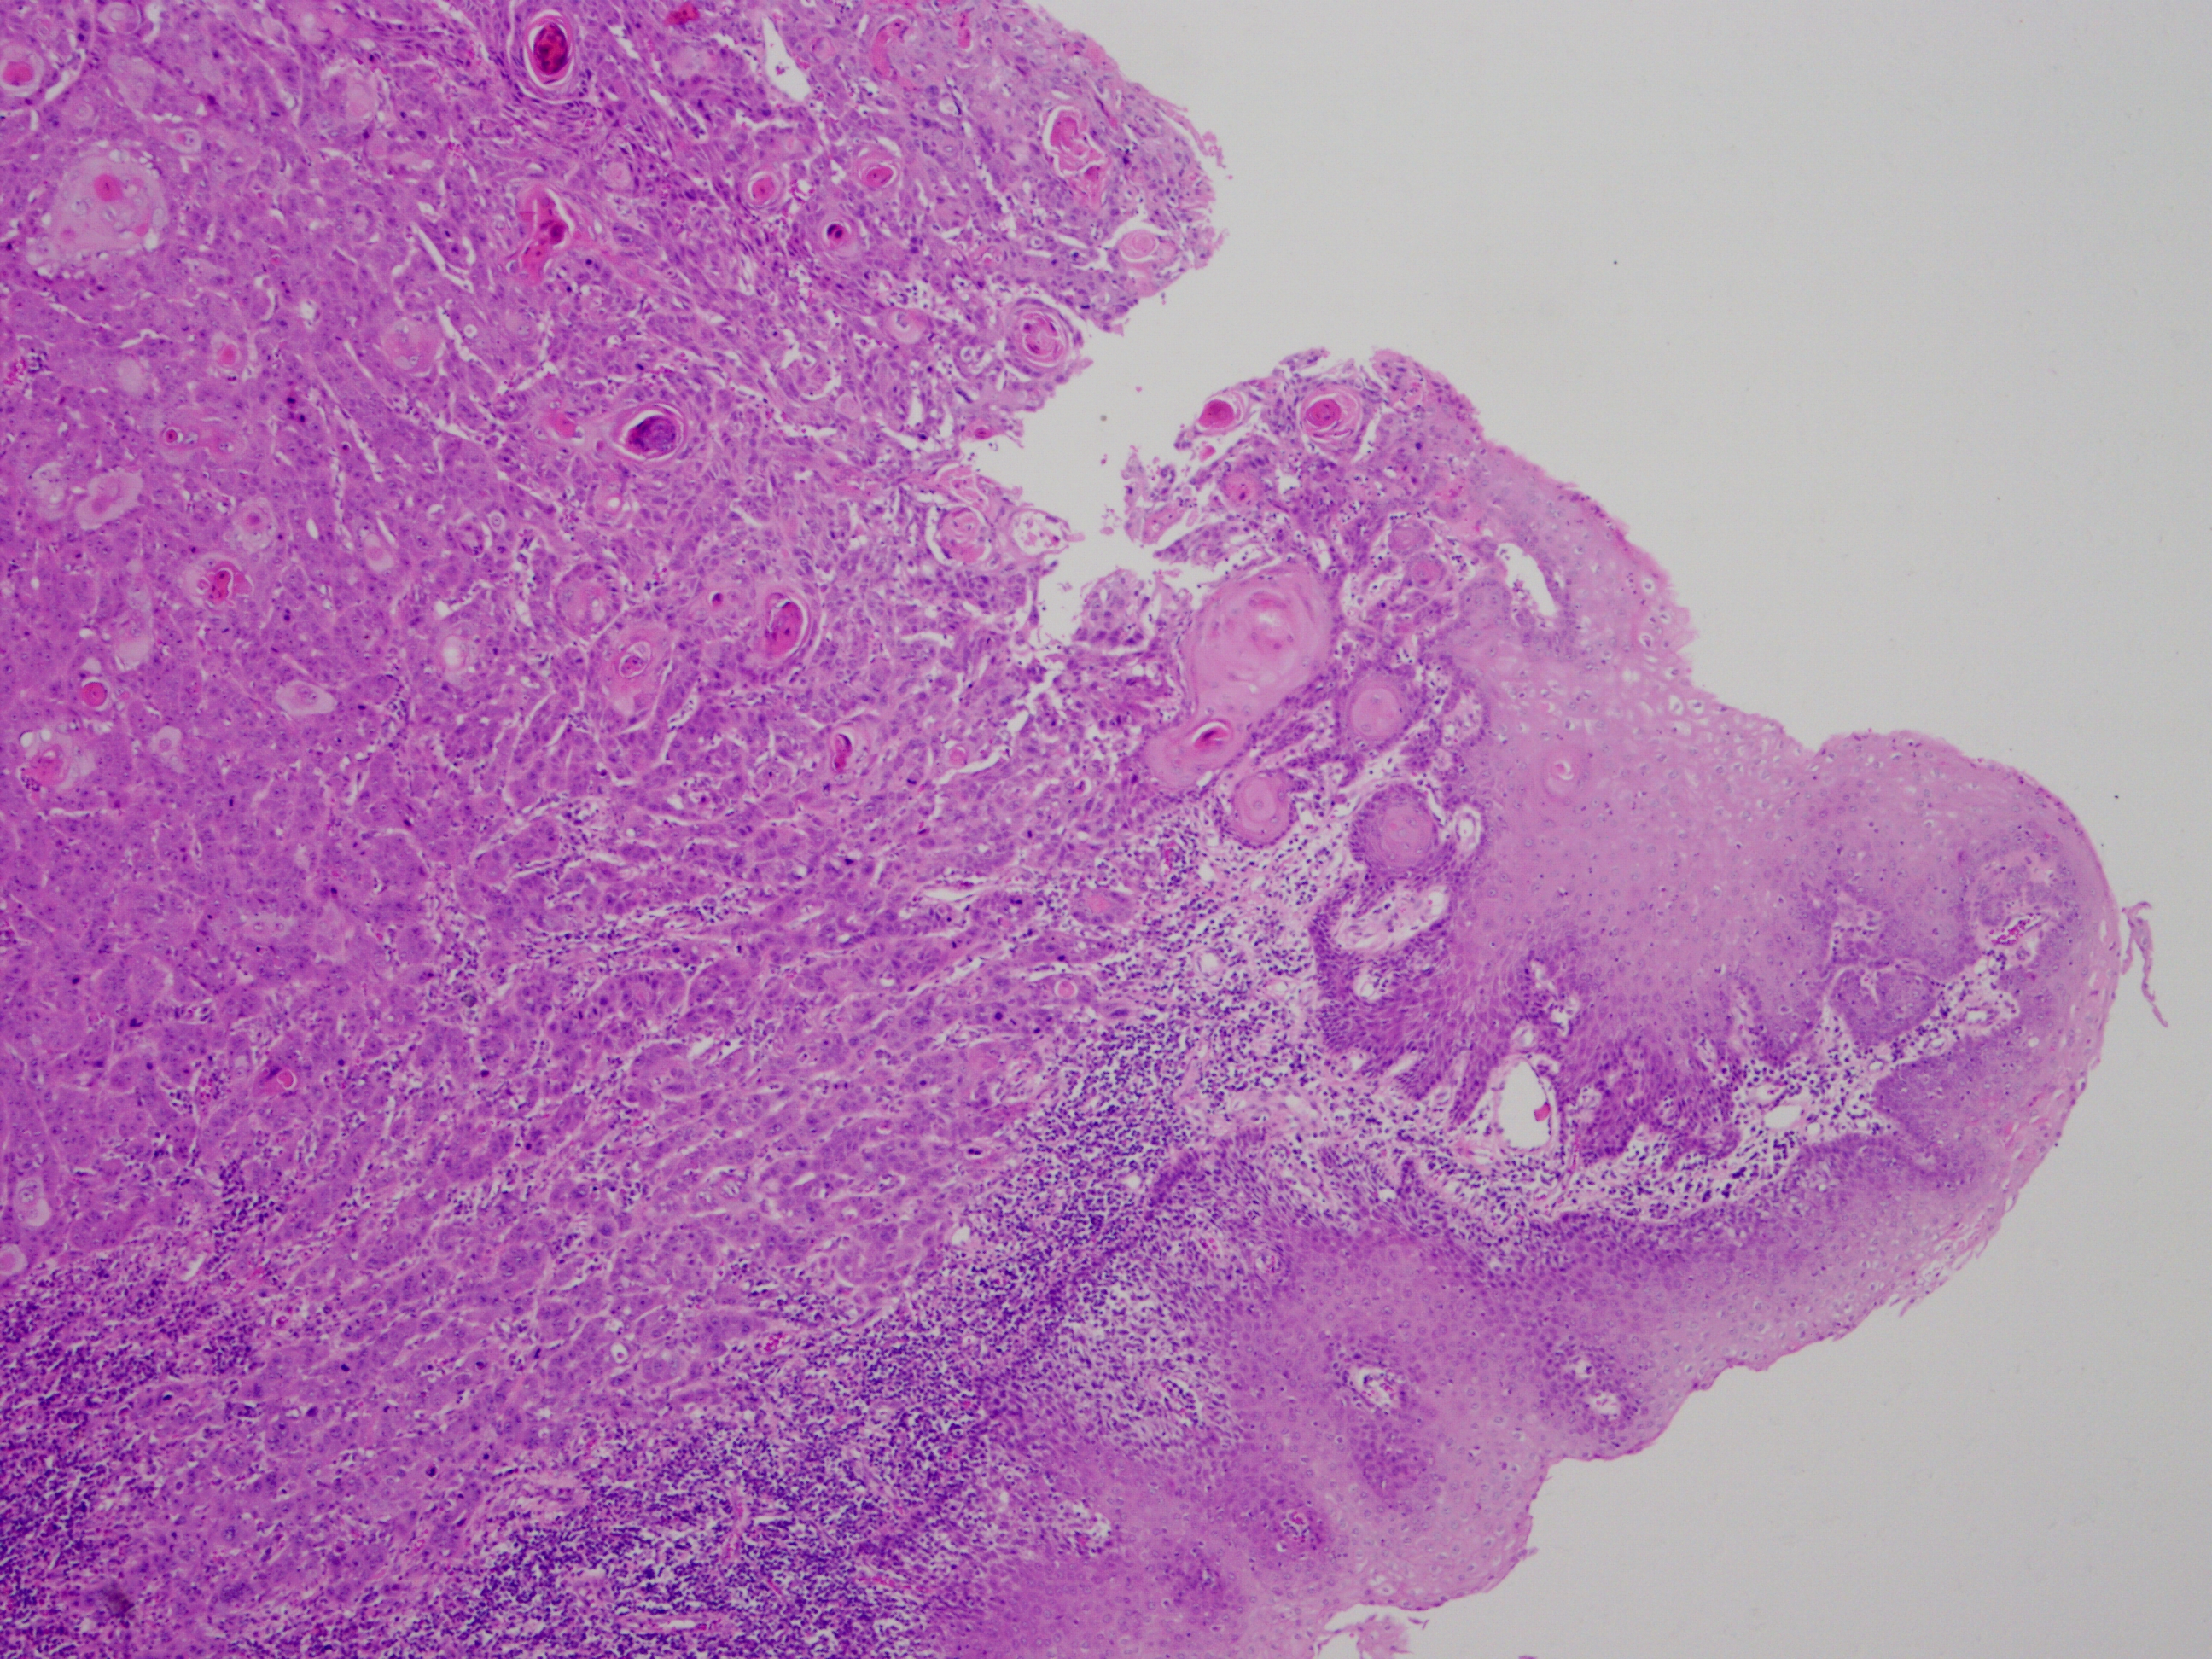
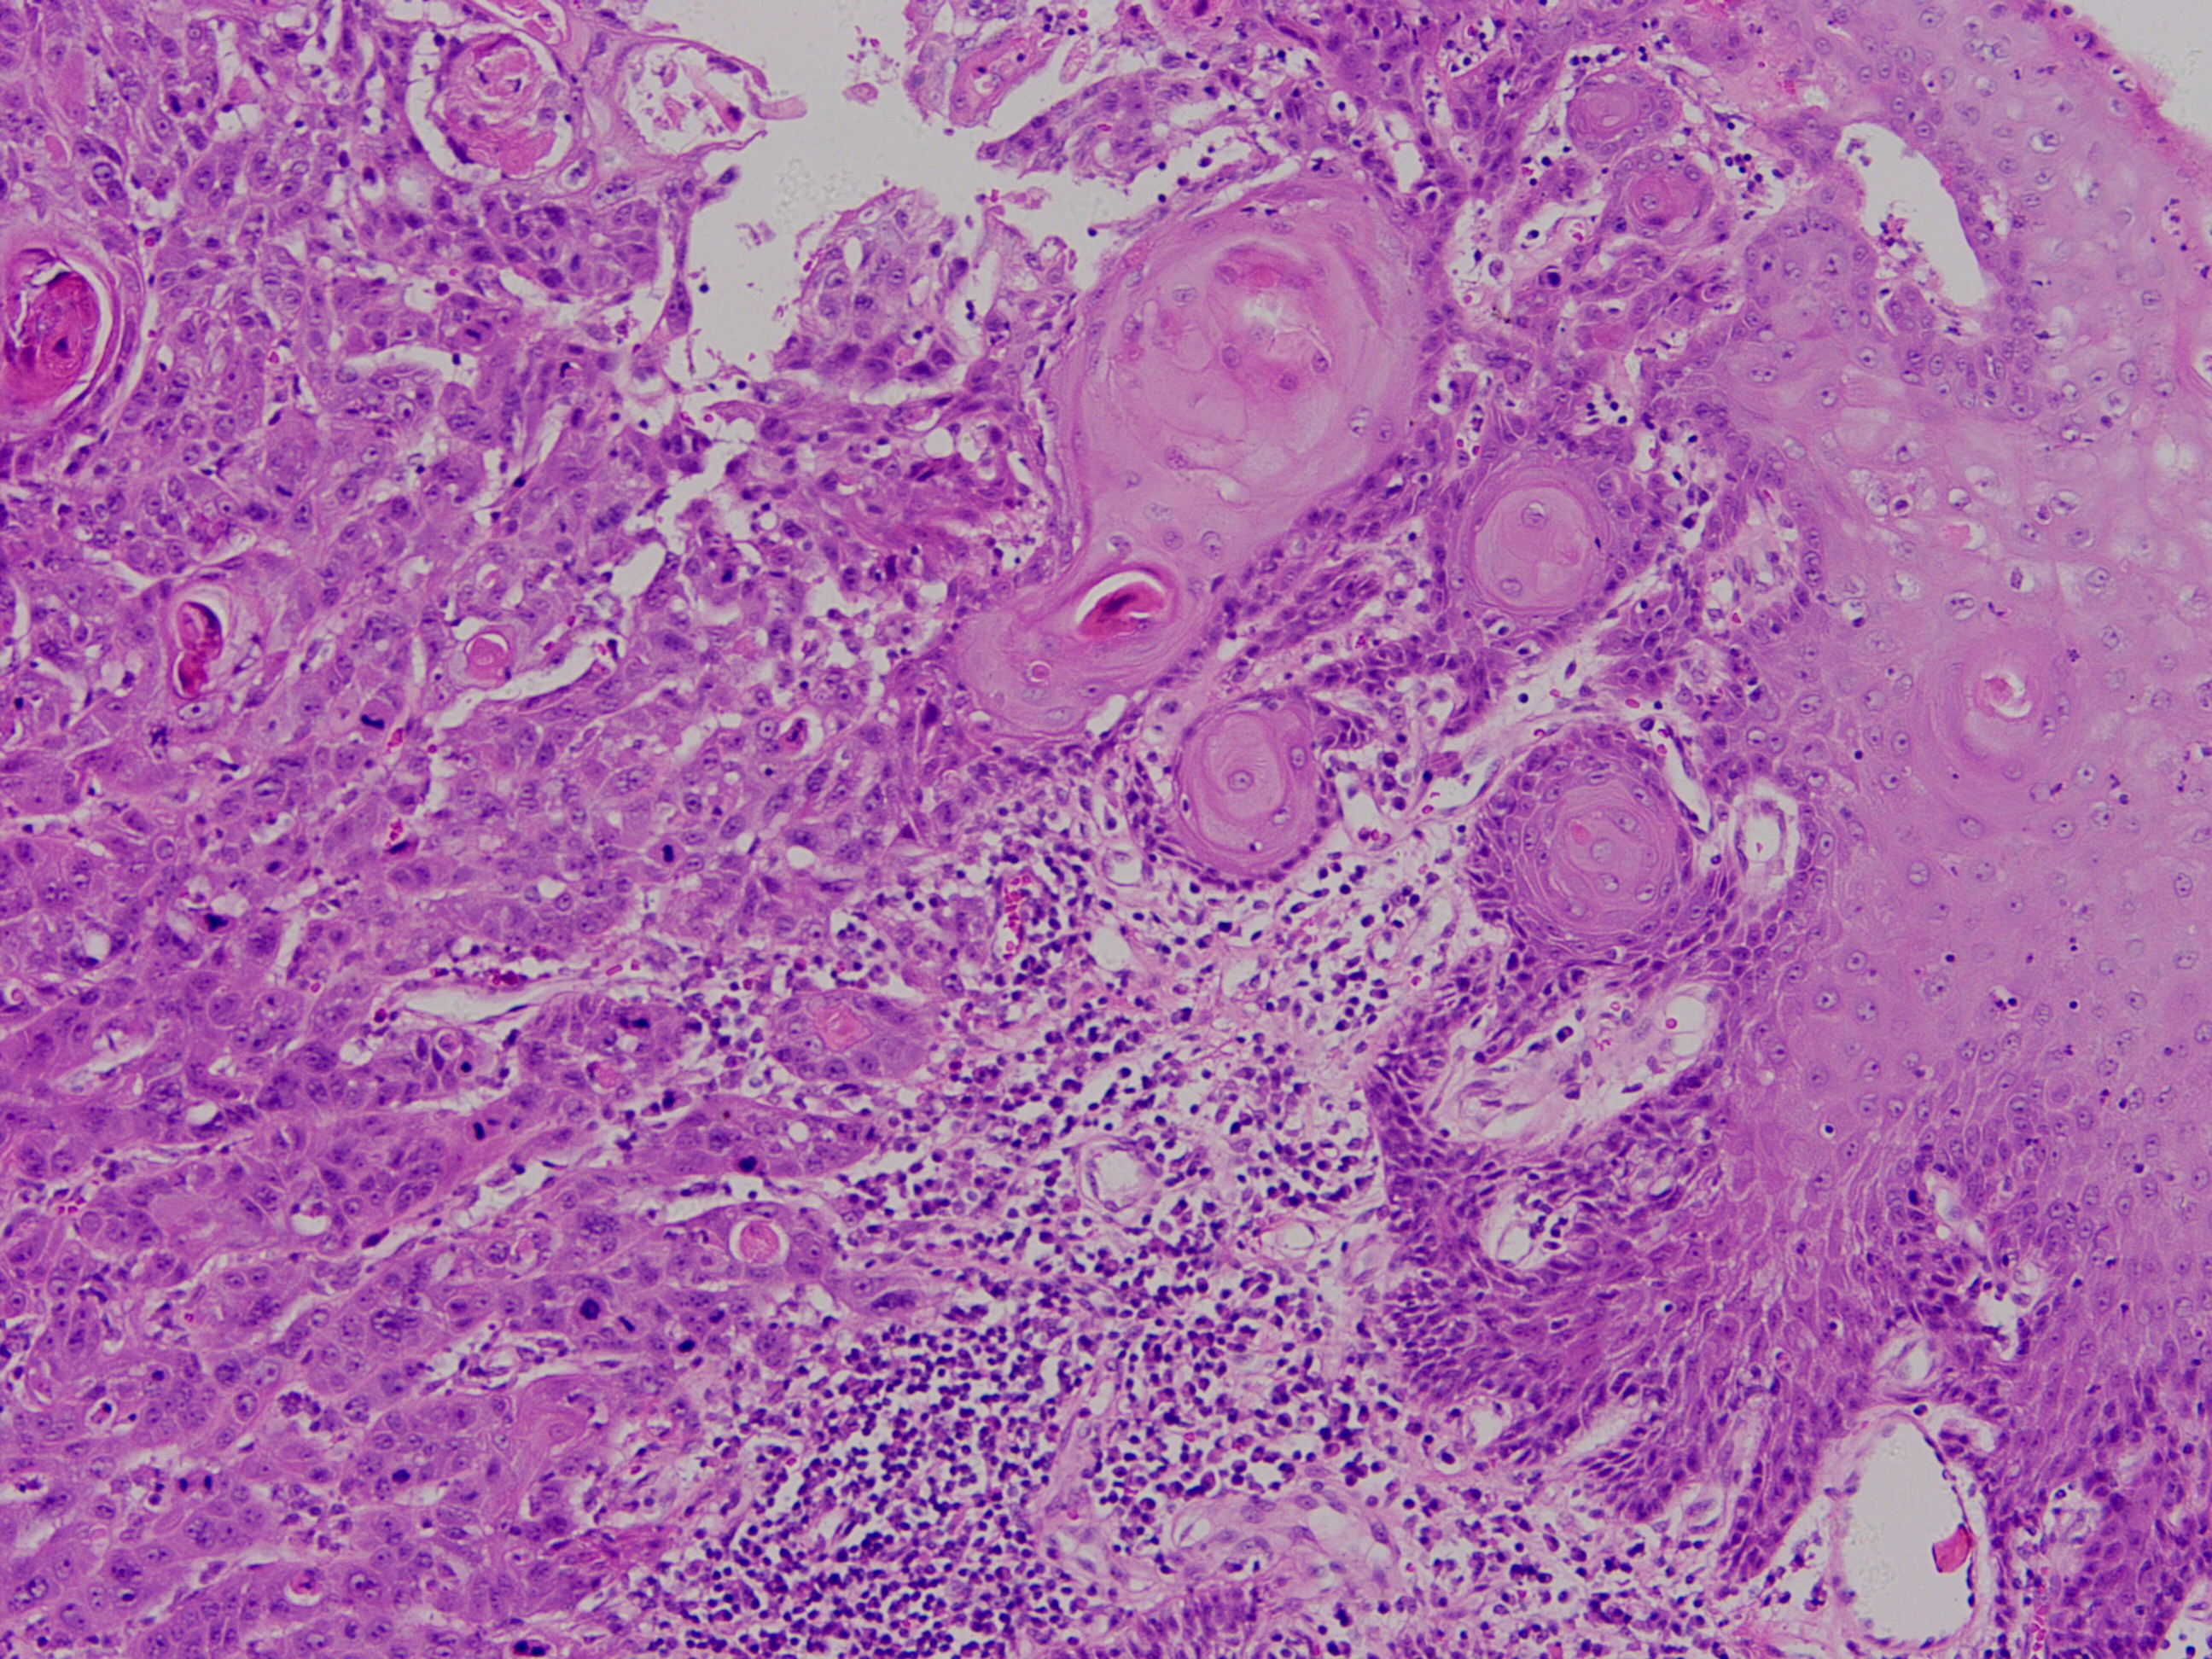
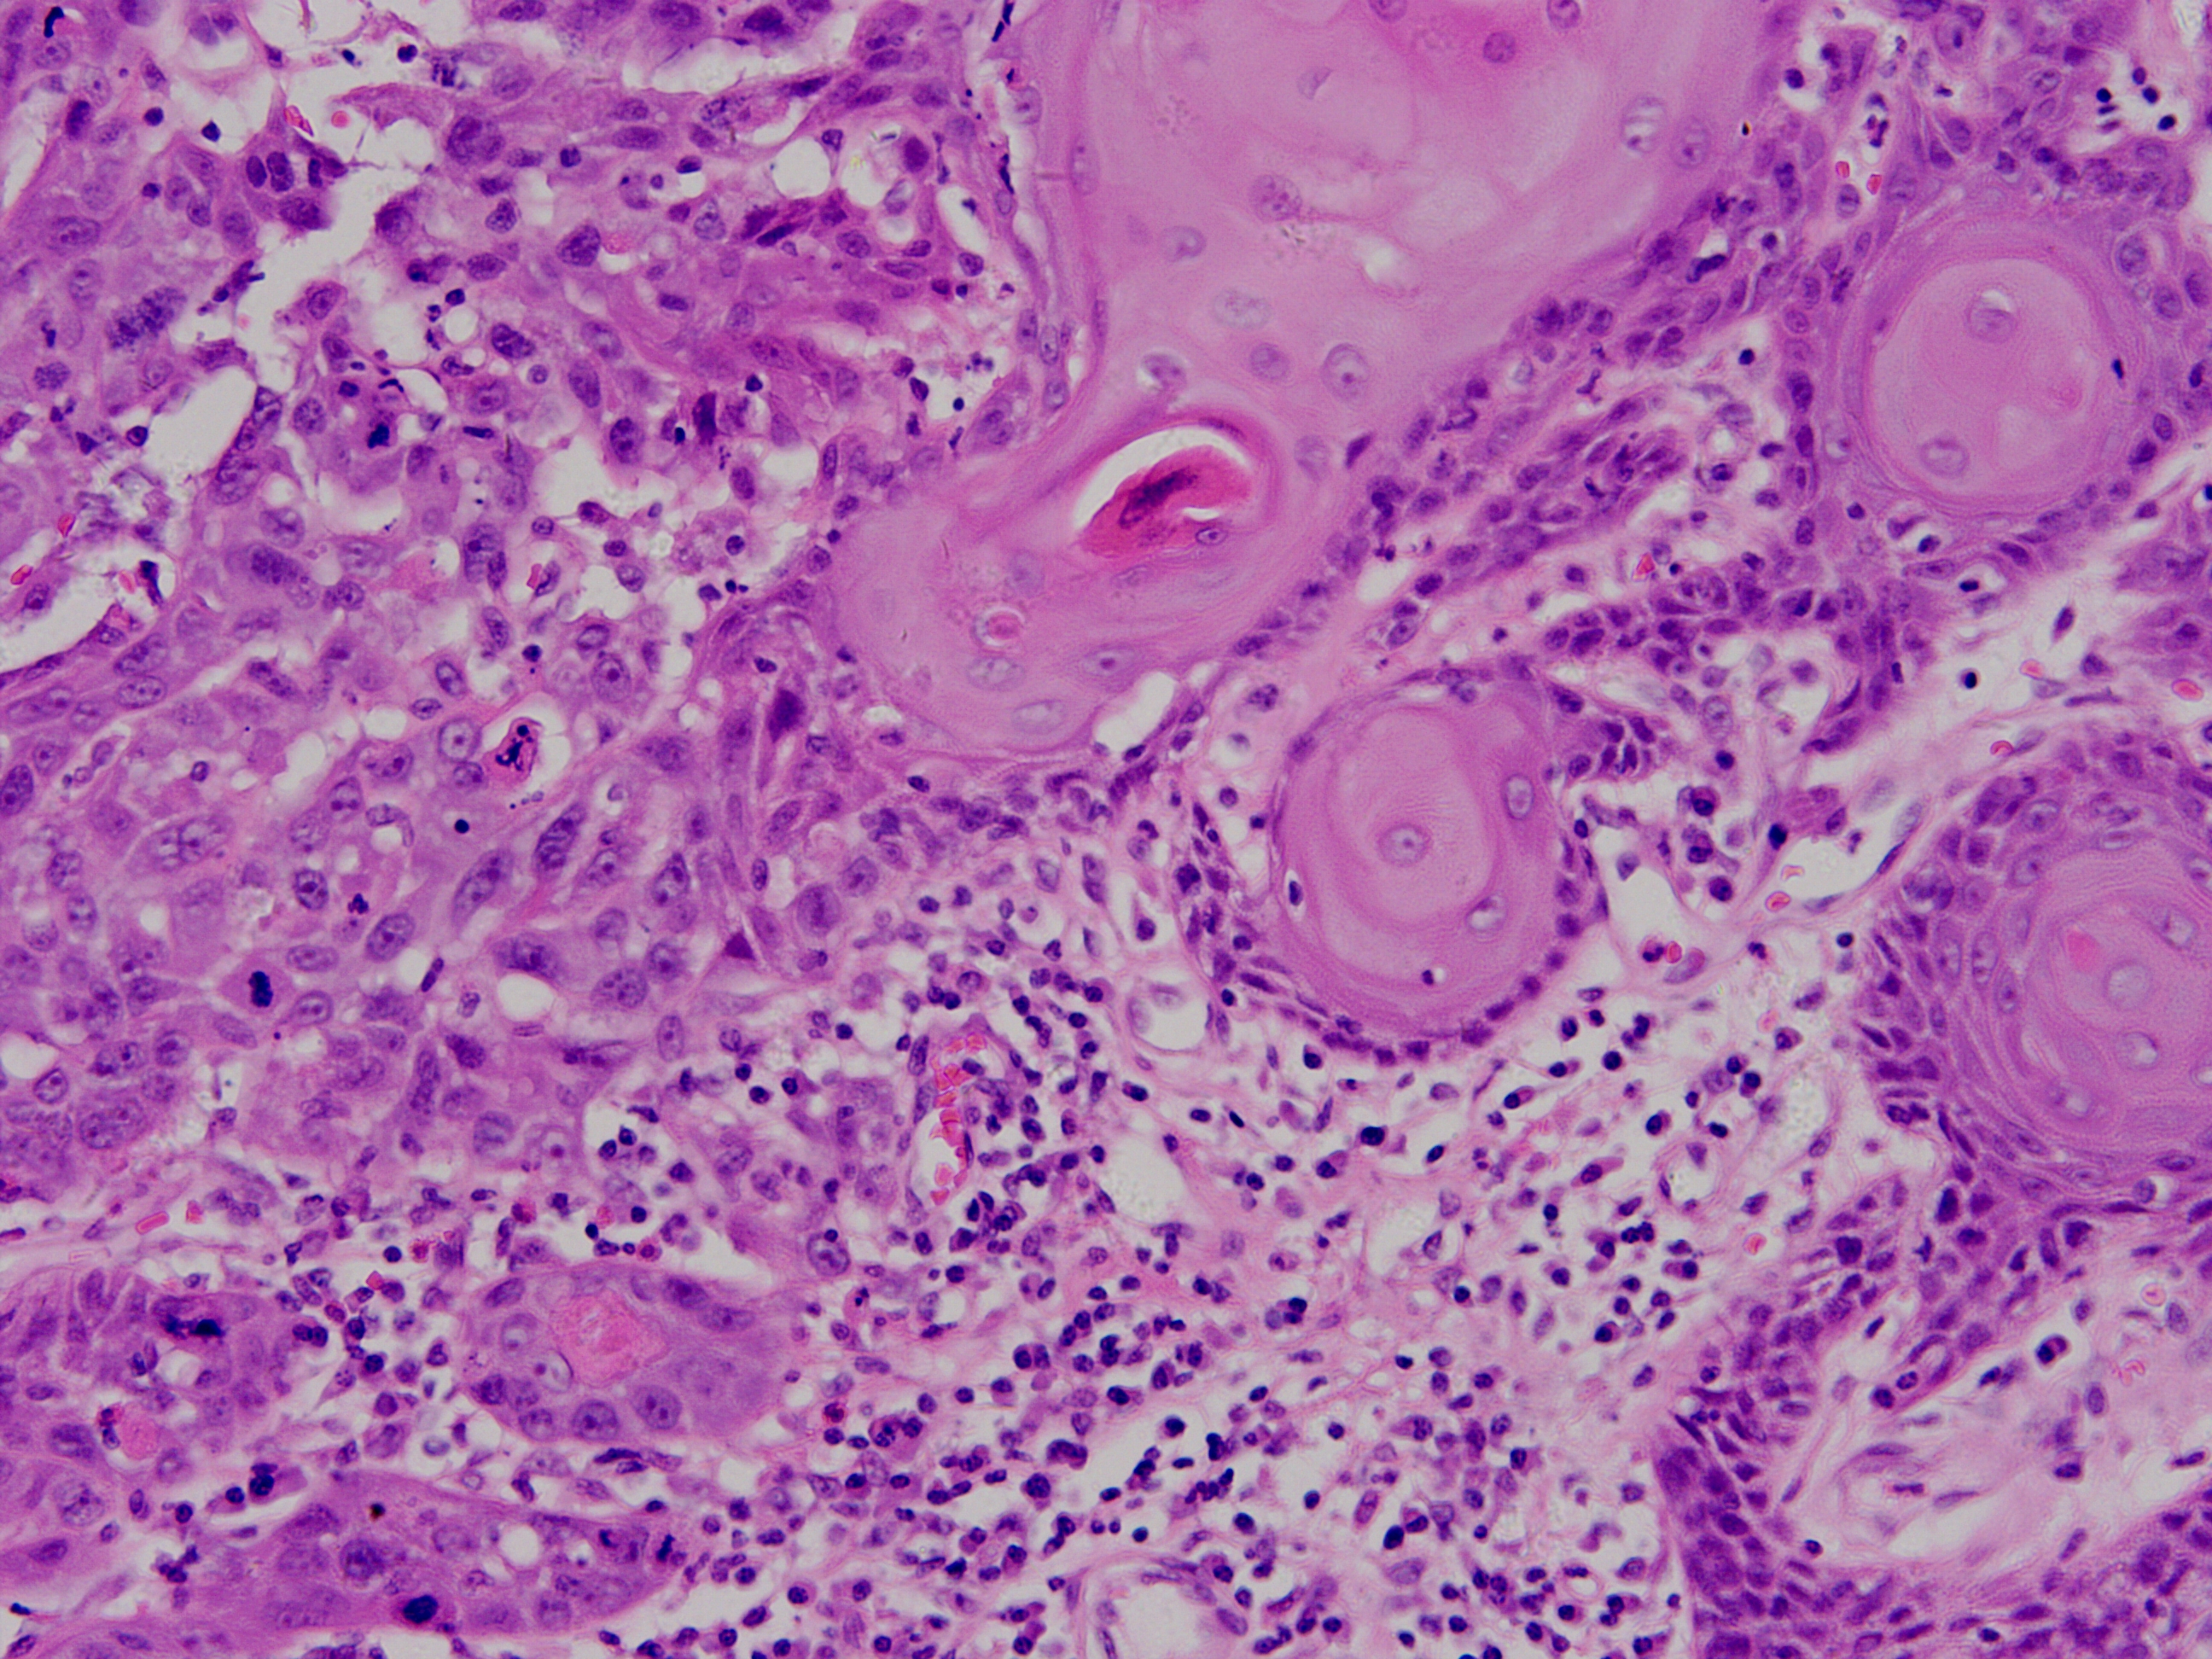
Hematoxylin and eosin section from the oropharynx or palate, with the lesion photographed through the microscope at ×40, ×100 and ×200, in that order.
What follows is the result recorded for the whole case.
Pathology gave a diagnosis of poorly differentiated squamous cell carcinoma of the oropharynx or palate.